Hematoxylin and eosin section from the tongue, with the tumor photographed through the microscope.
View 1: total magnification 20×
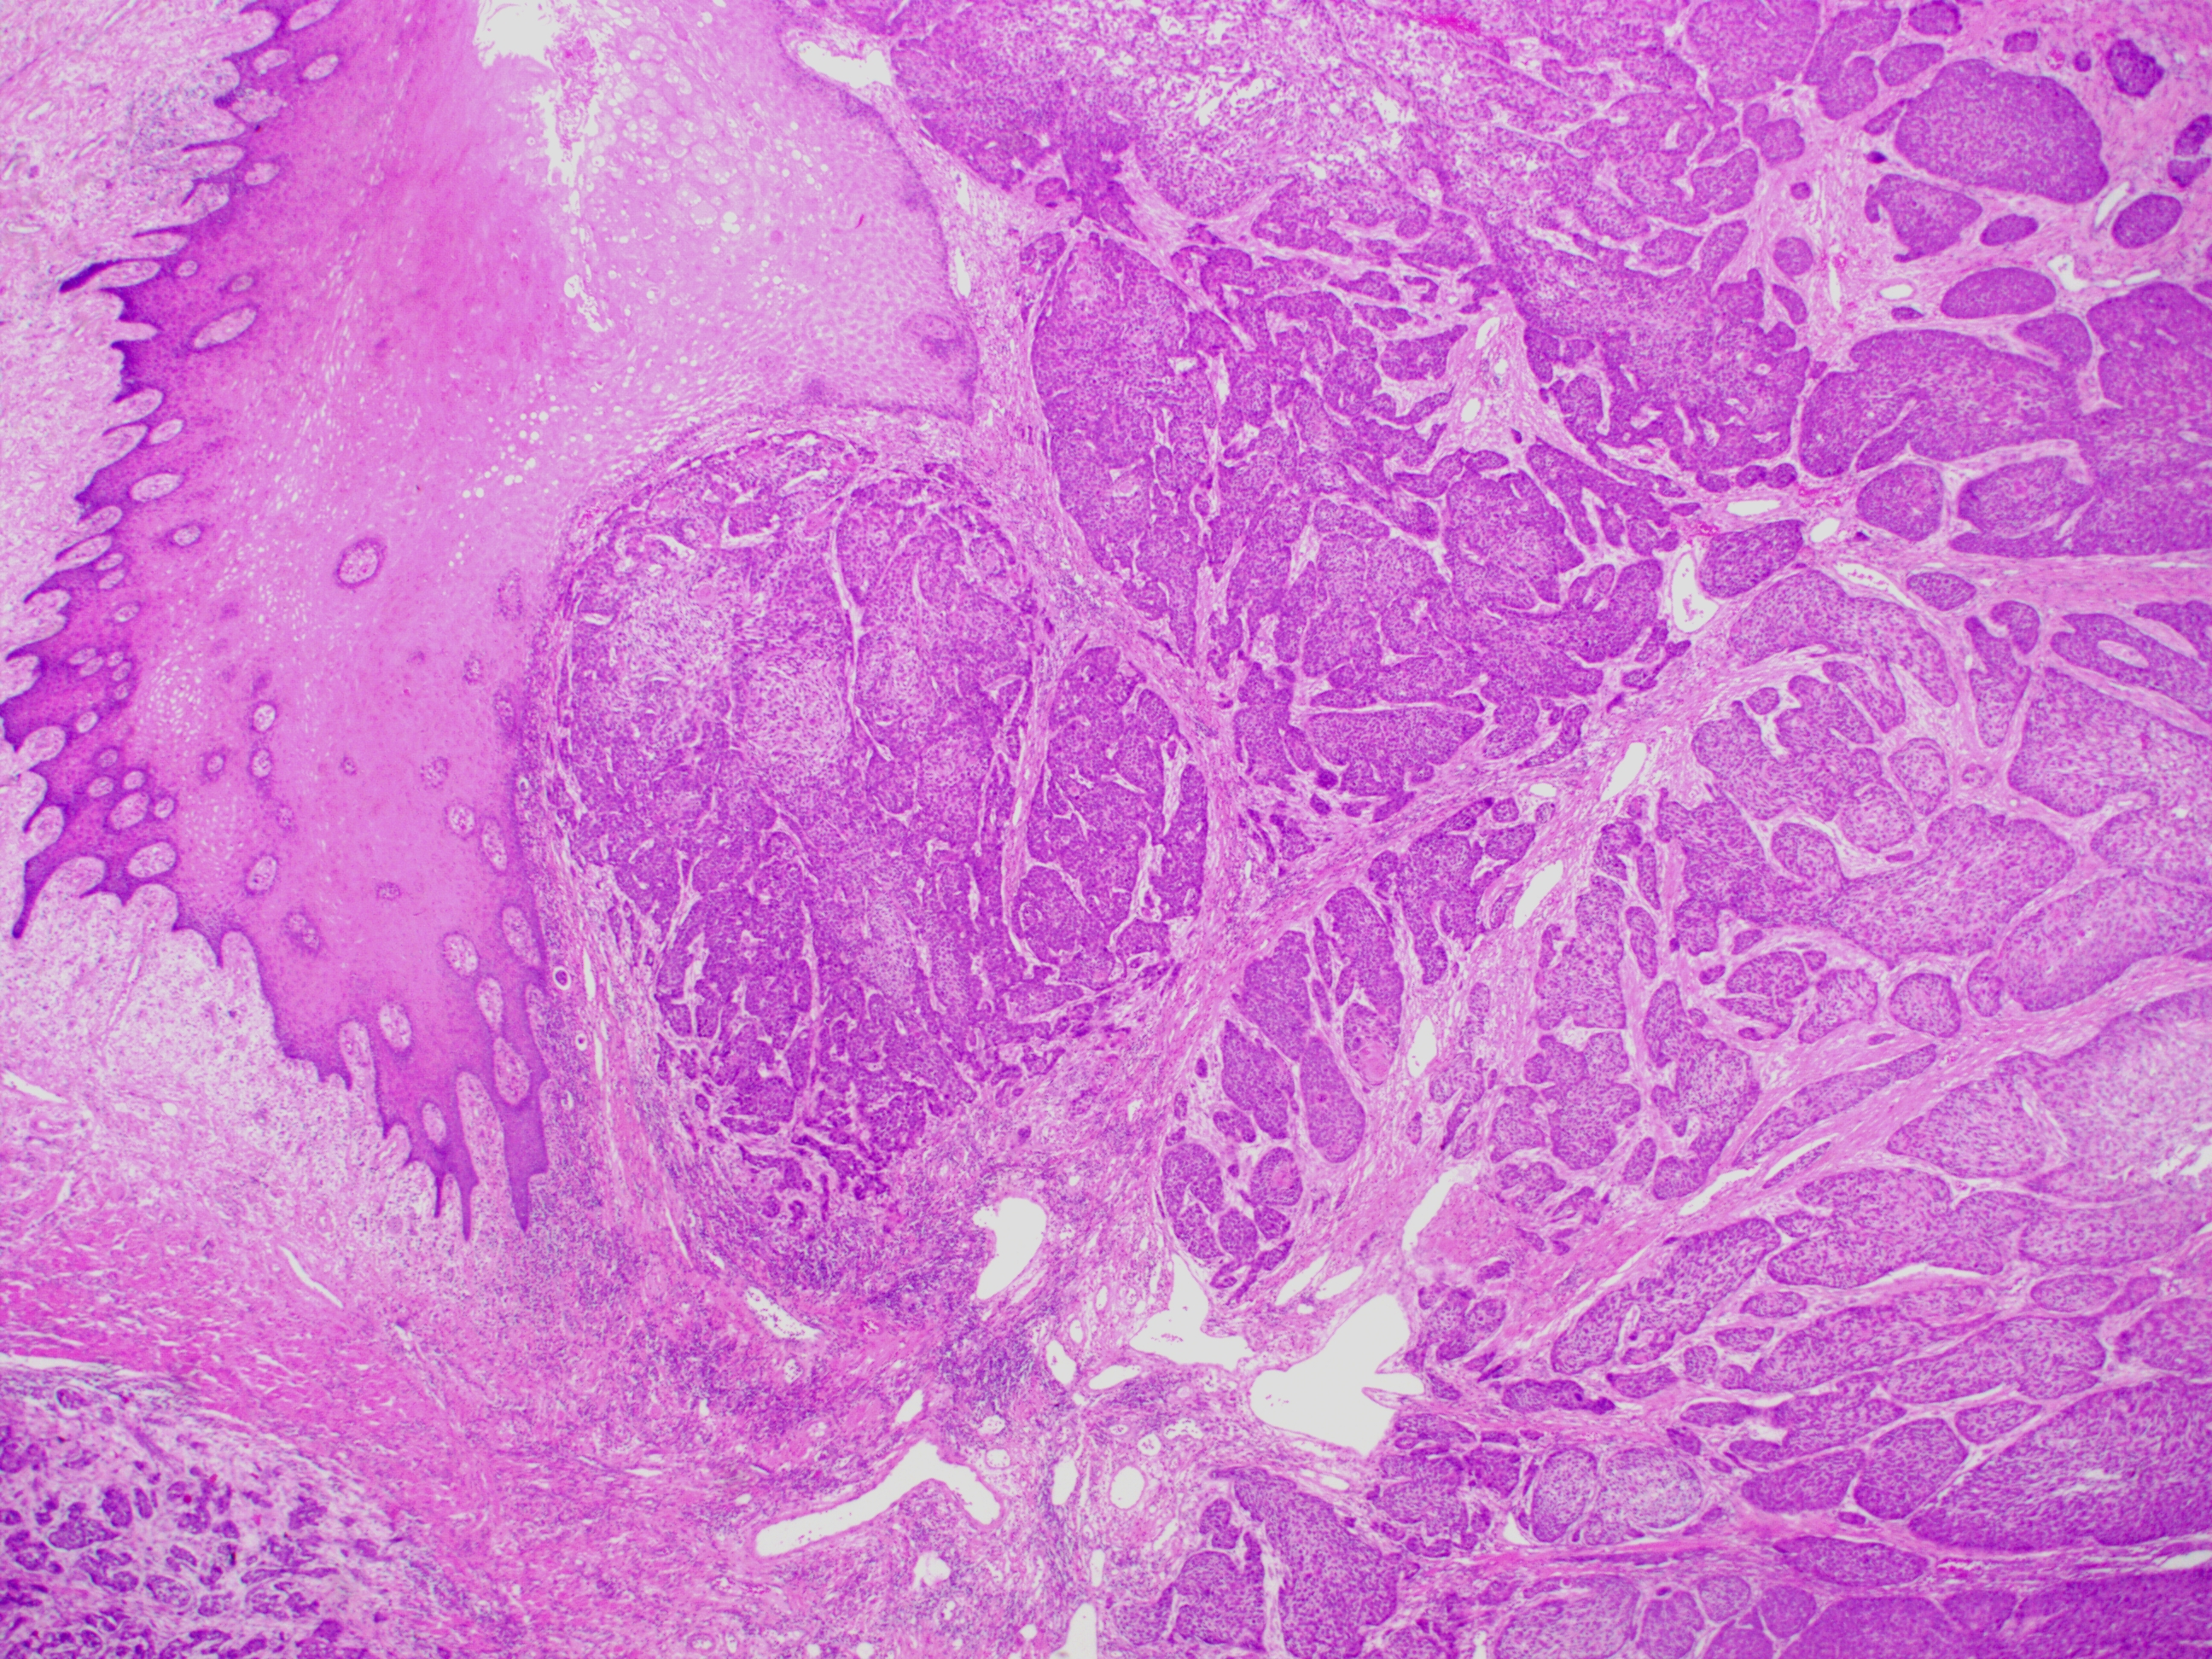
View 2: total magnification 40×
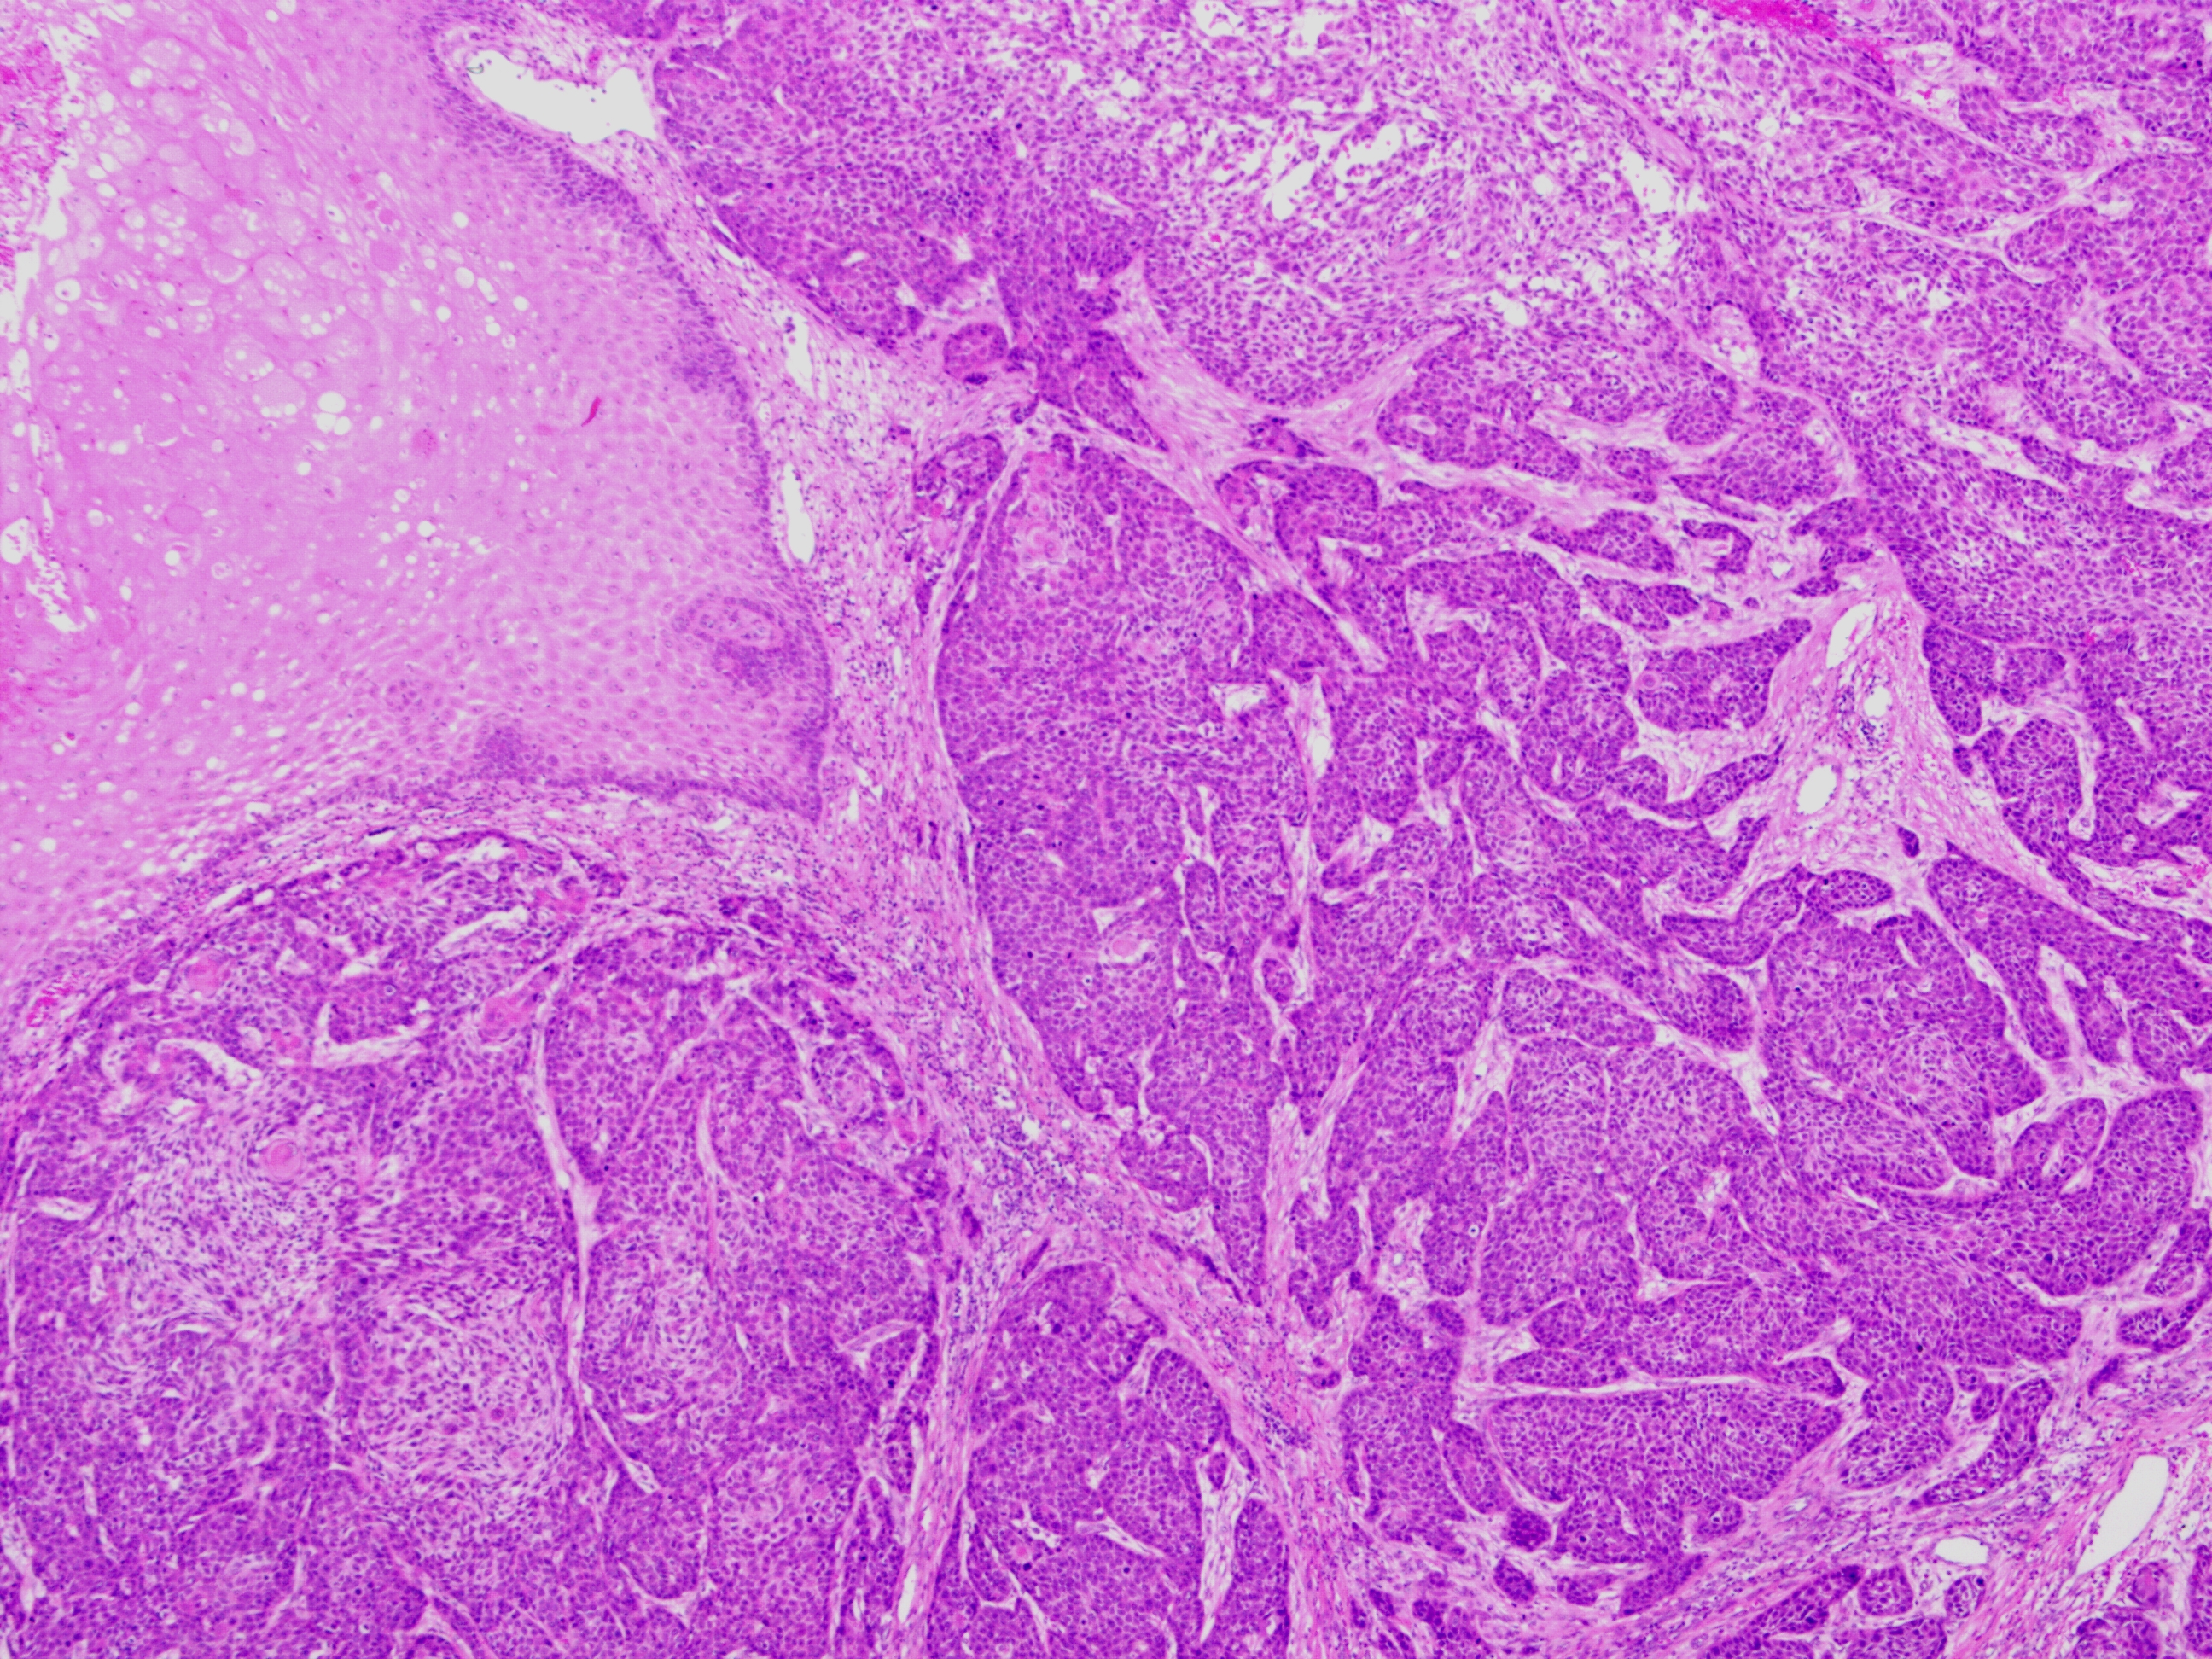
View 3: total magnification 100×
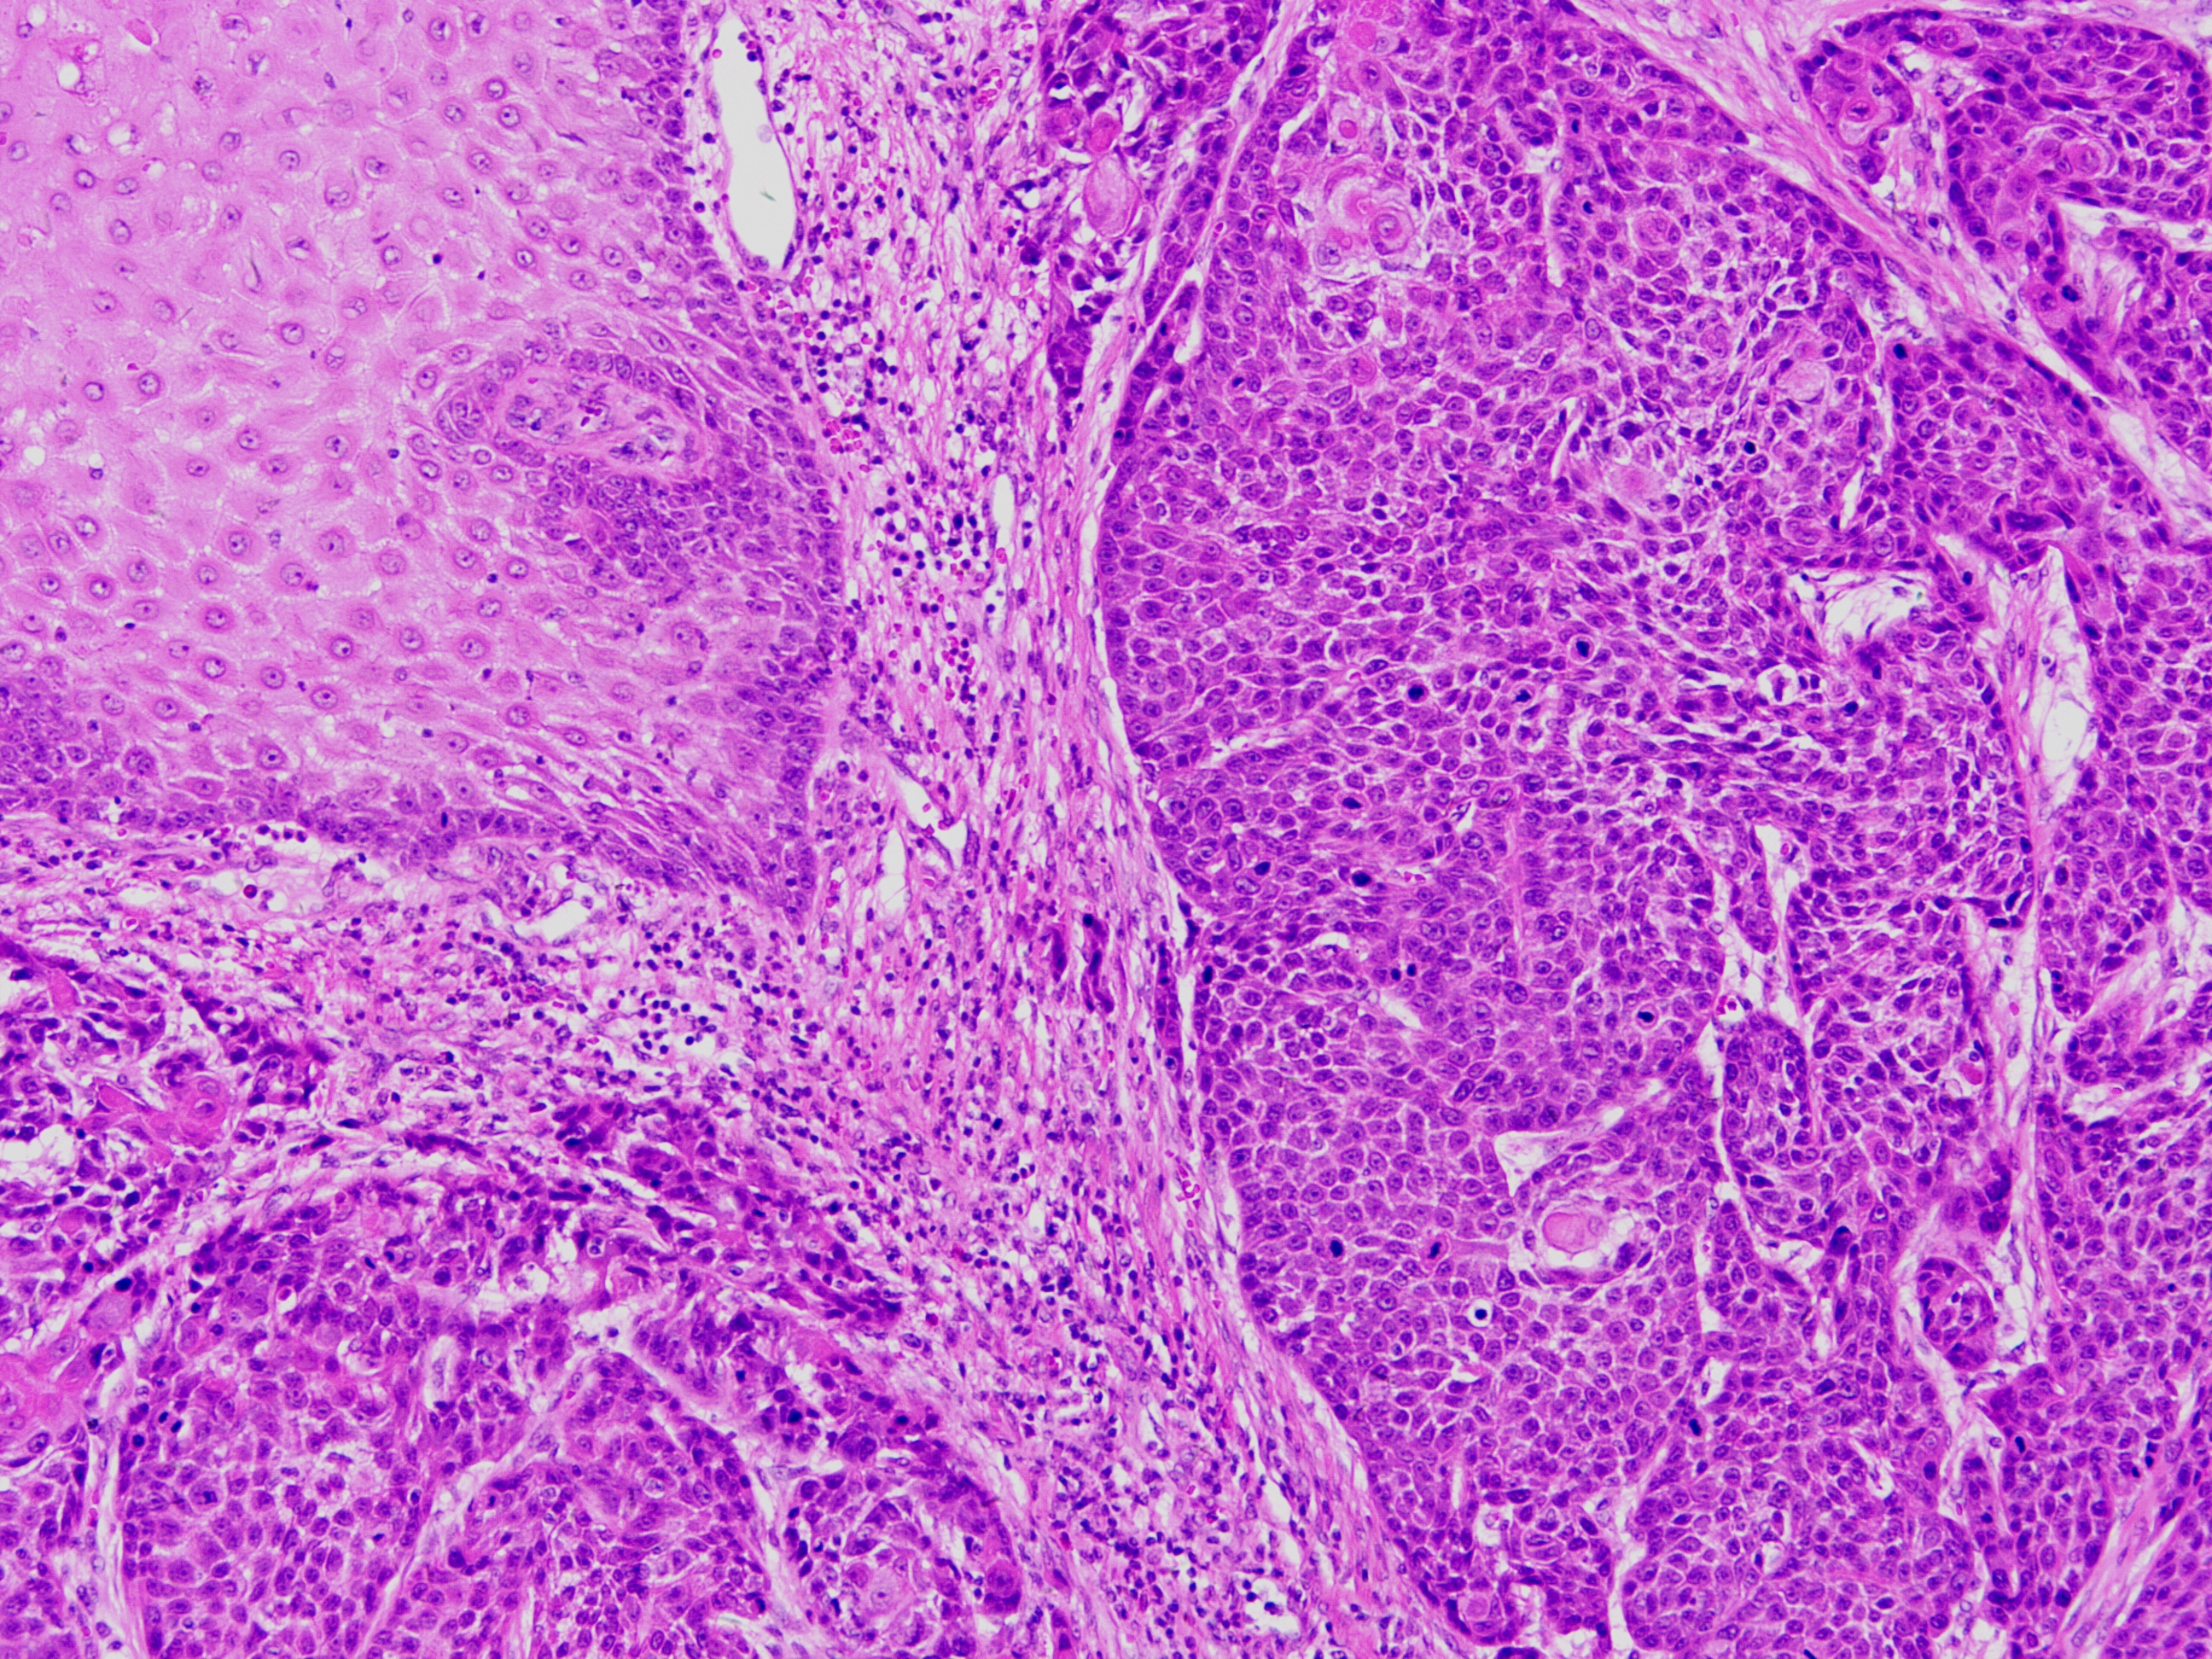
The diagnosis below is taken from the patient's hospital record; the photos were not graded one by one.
Diagnosis: oral squamous cell carcinoma
Histologic grade: moderately differentiated